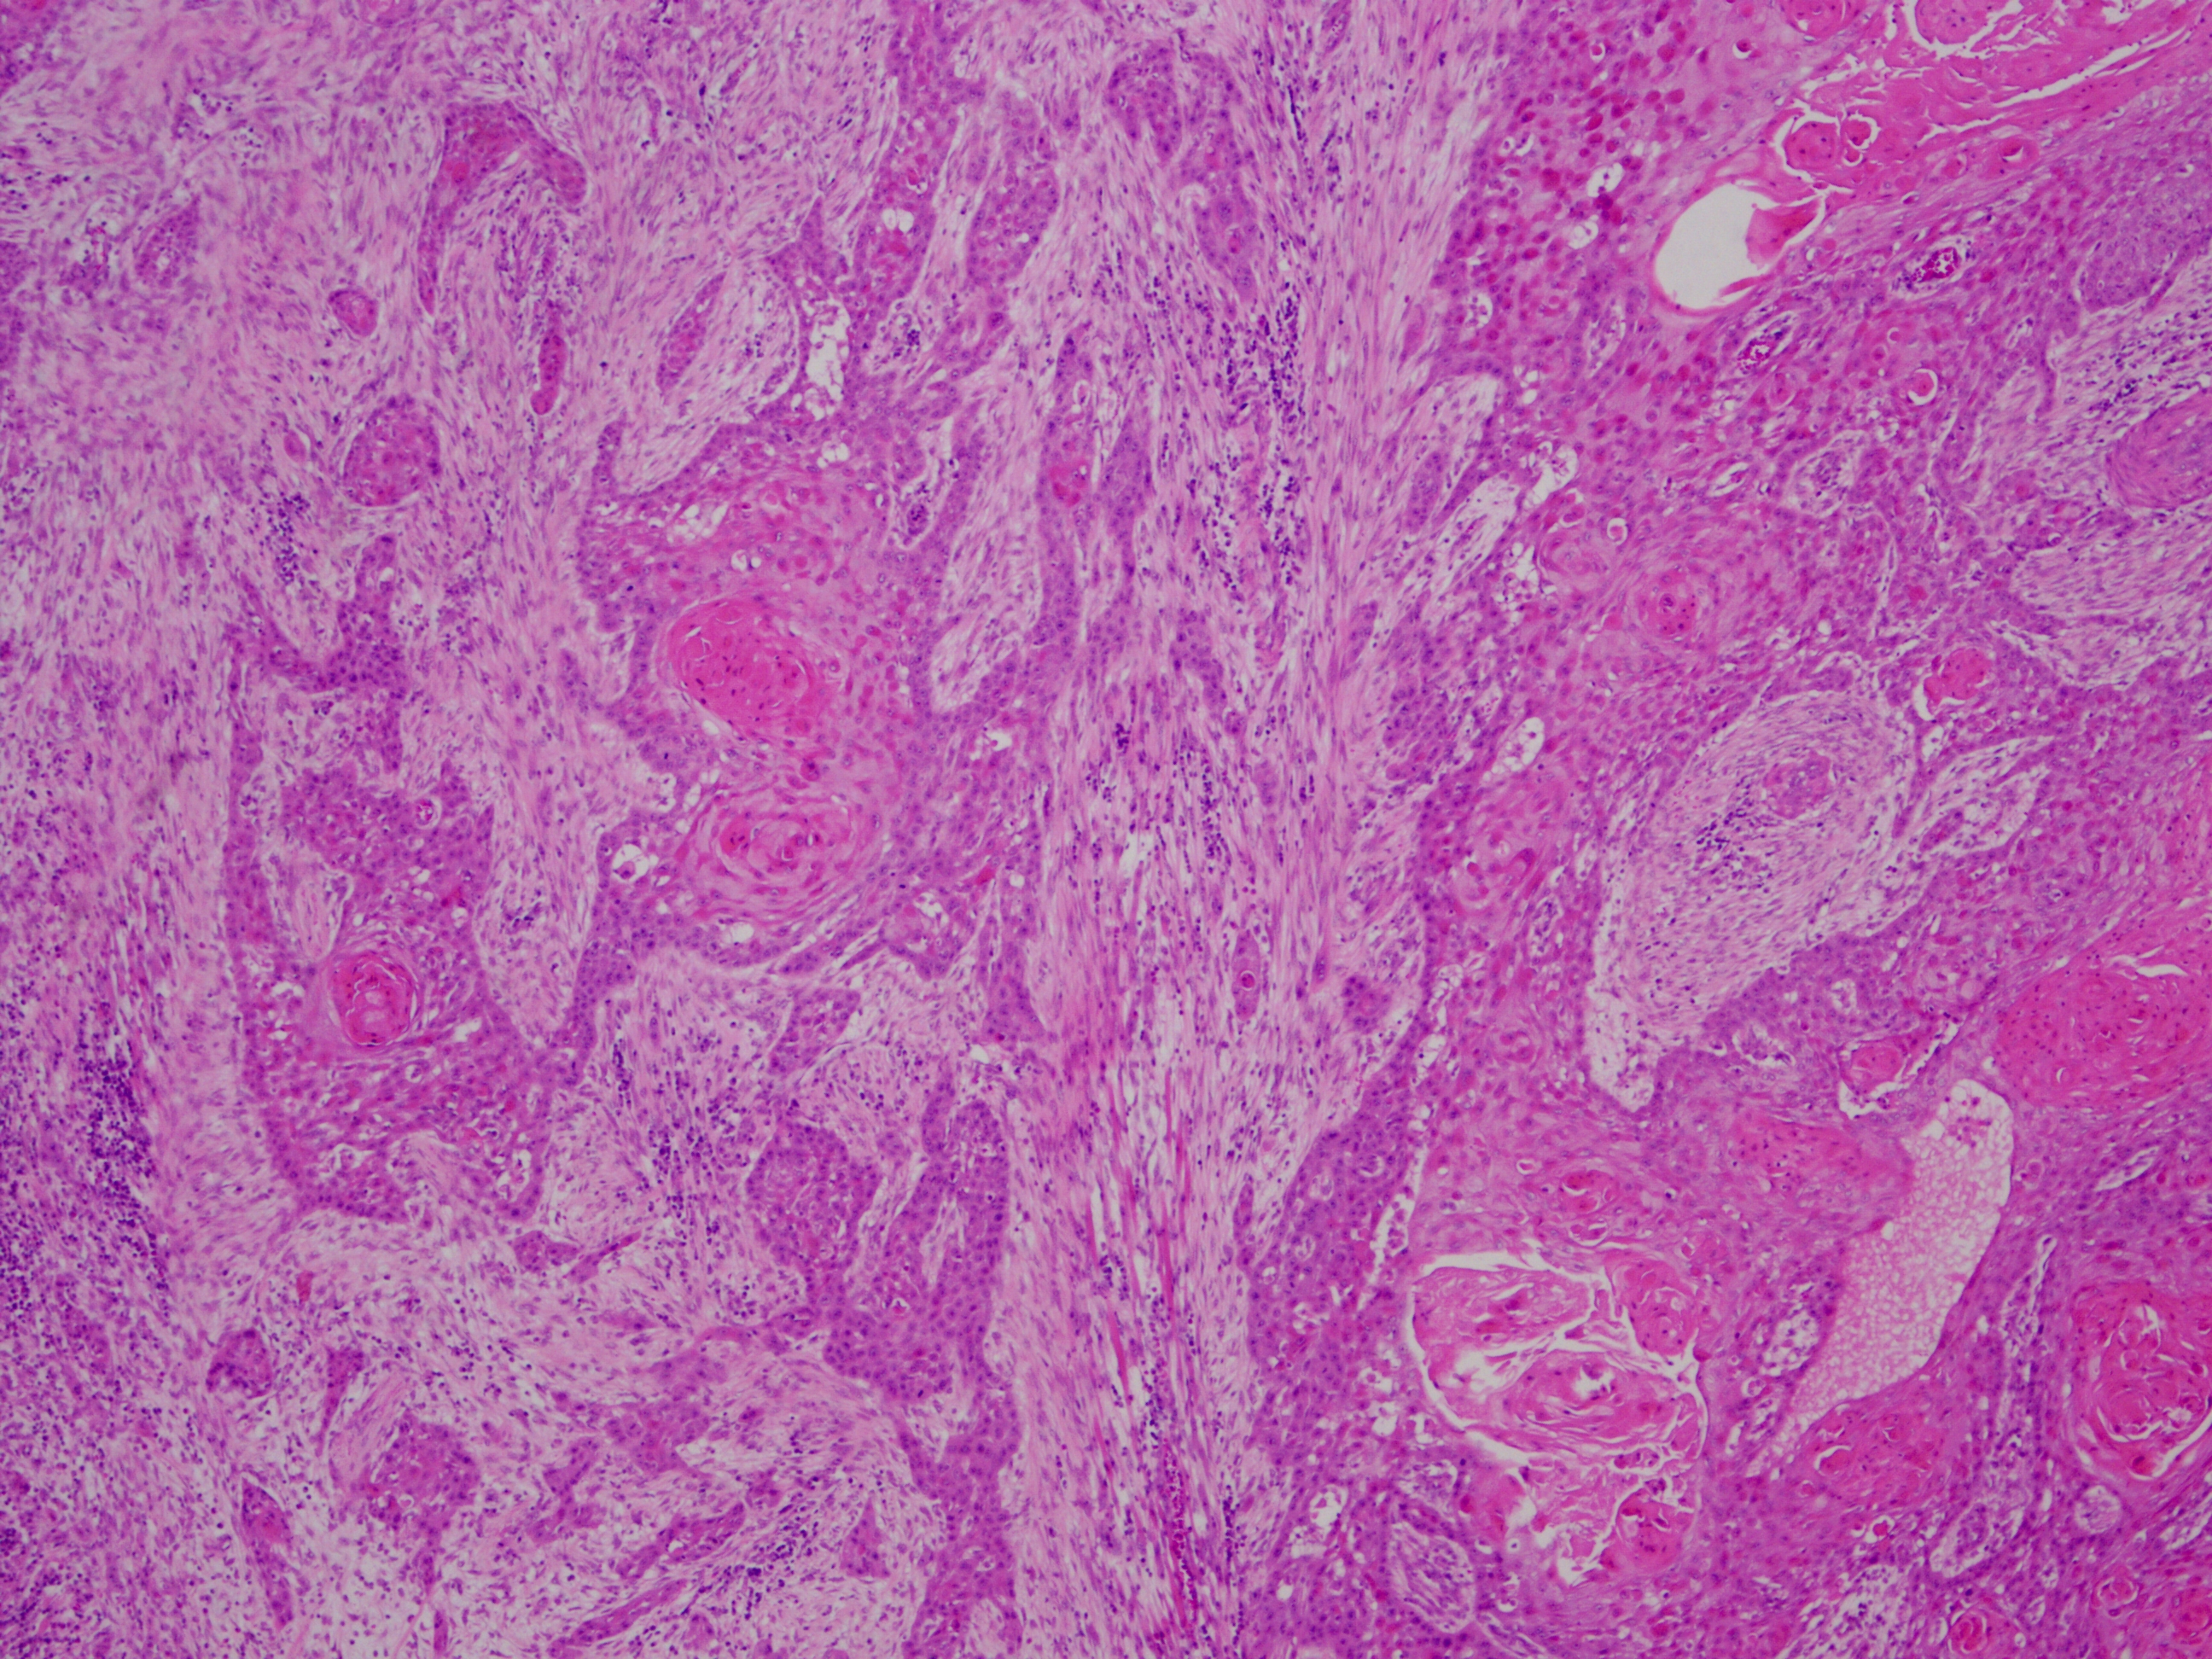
Image 1: H&E stain, ×40.
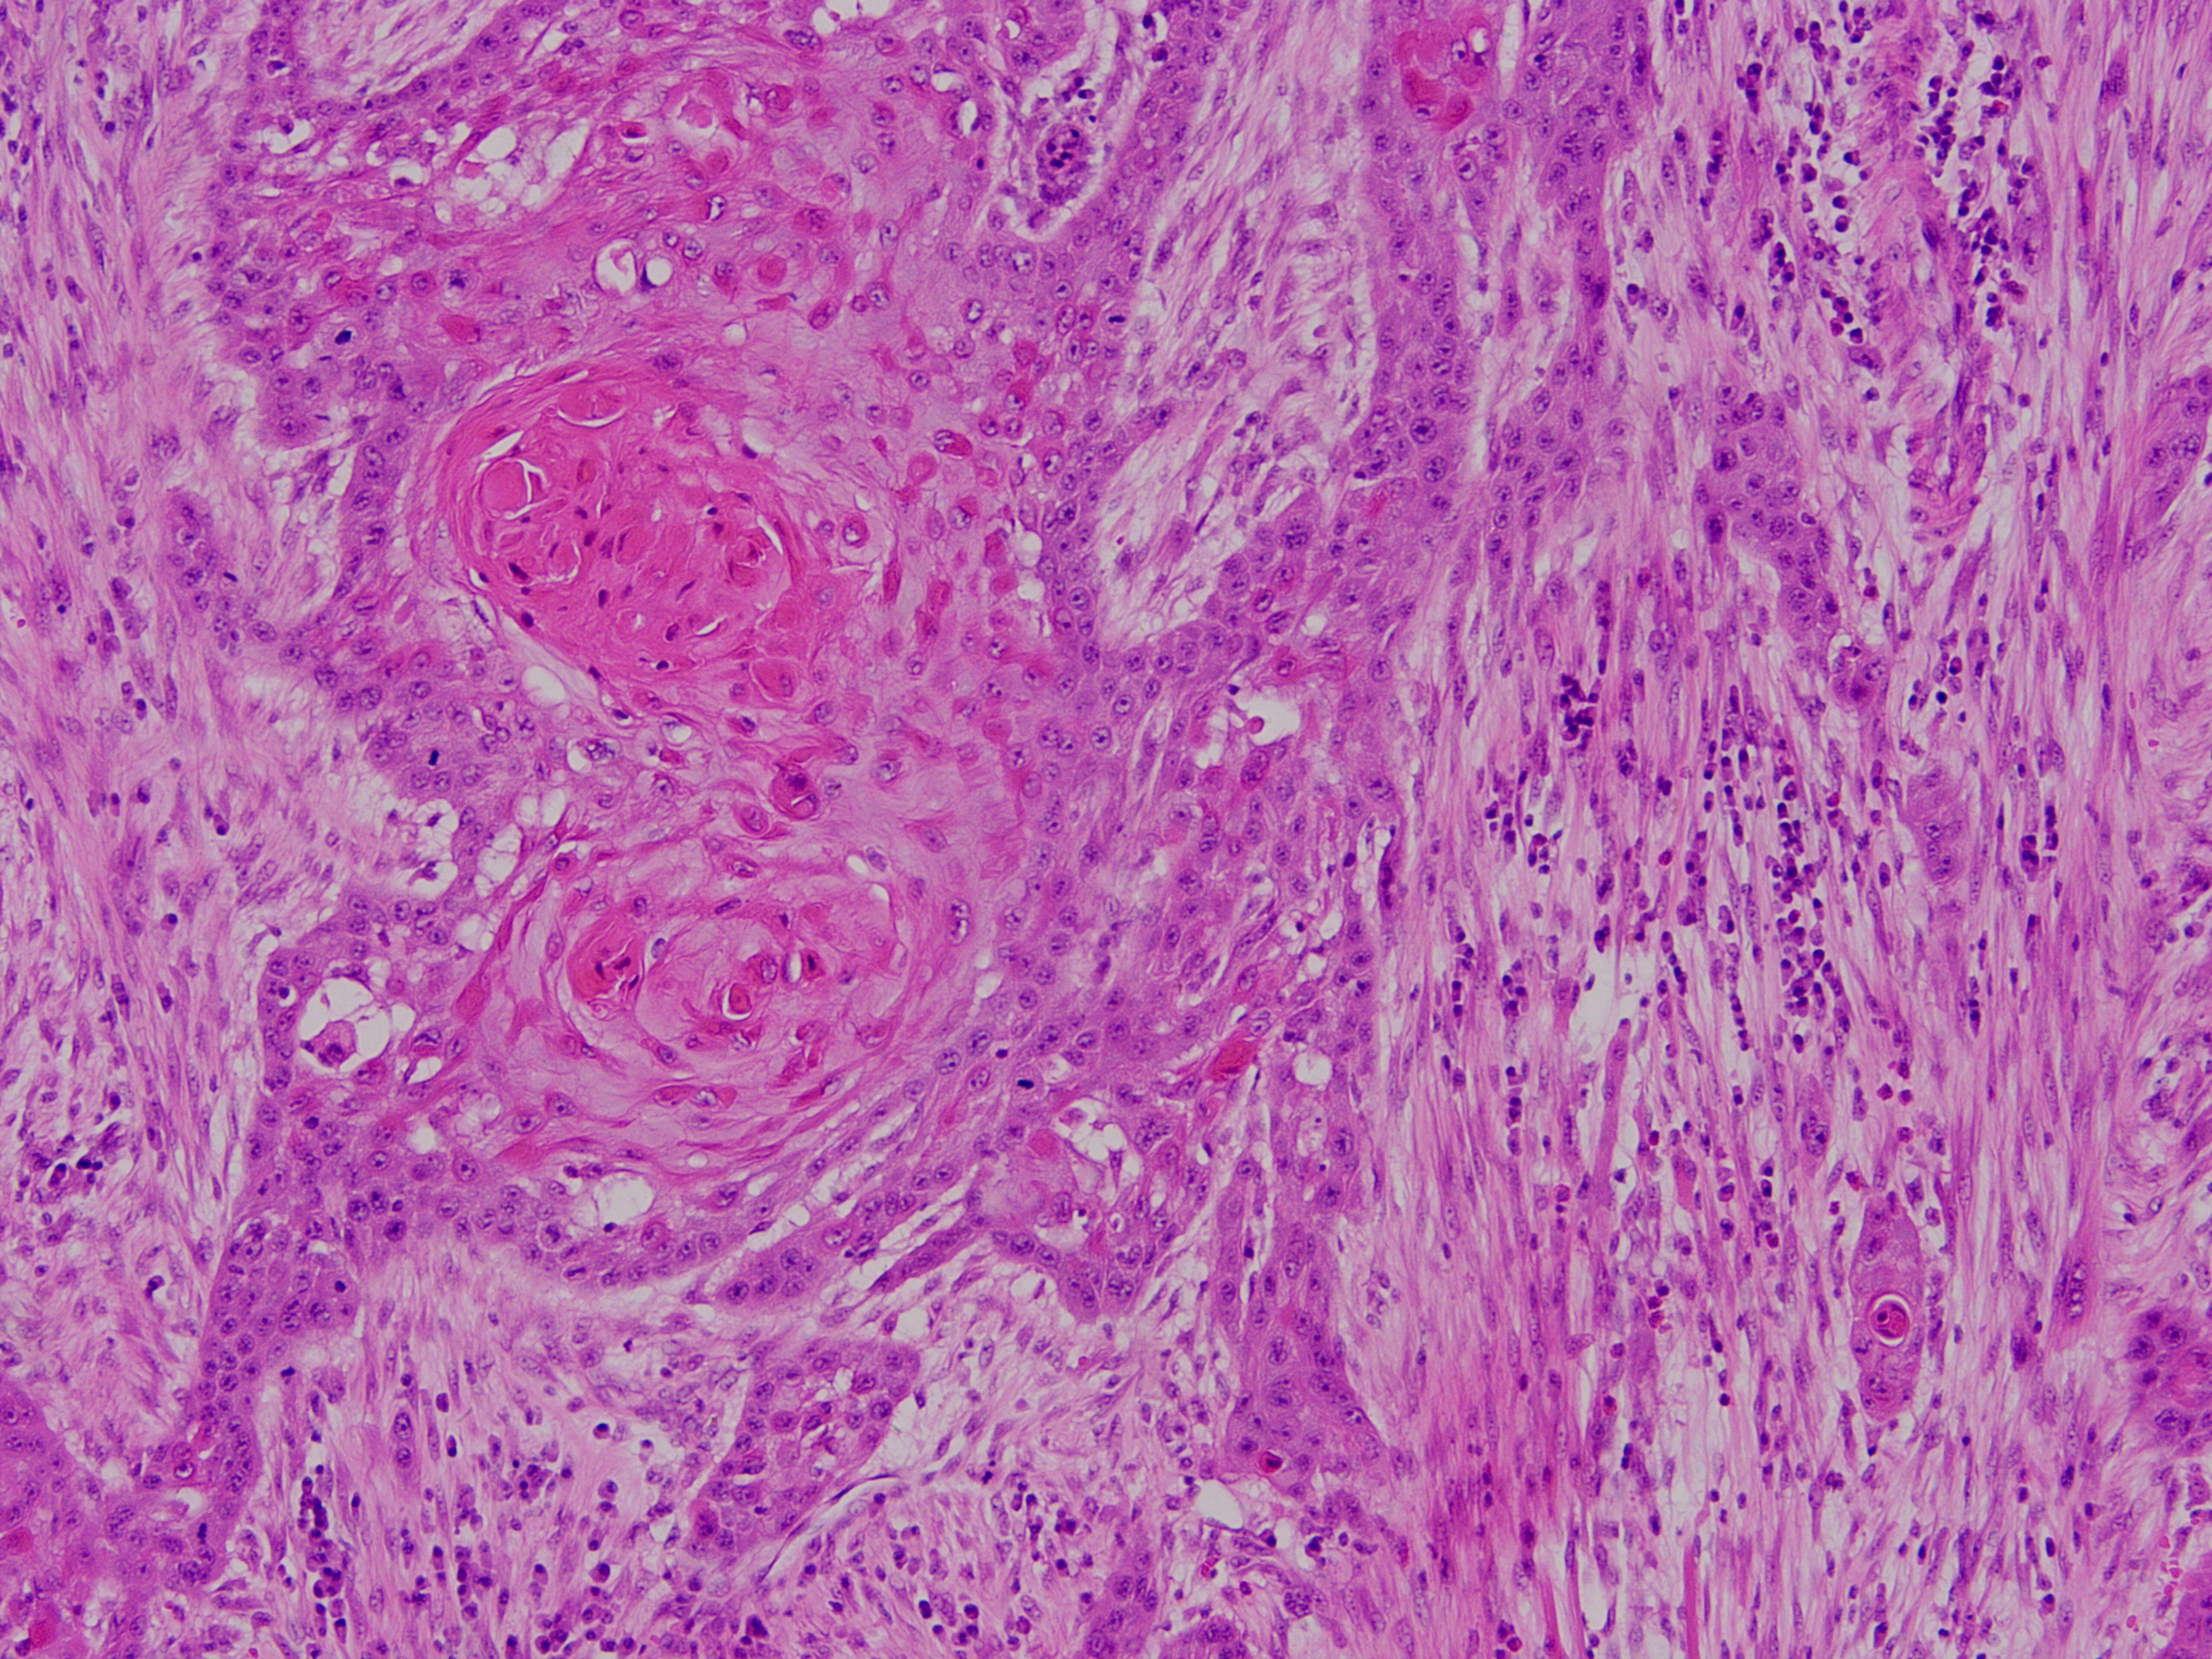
Image 2: H&E stain, ×100.
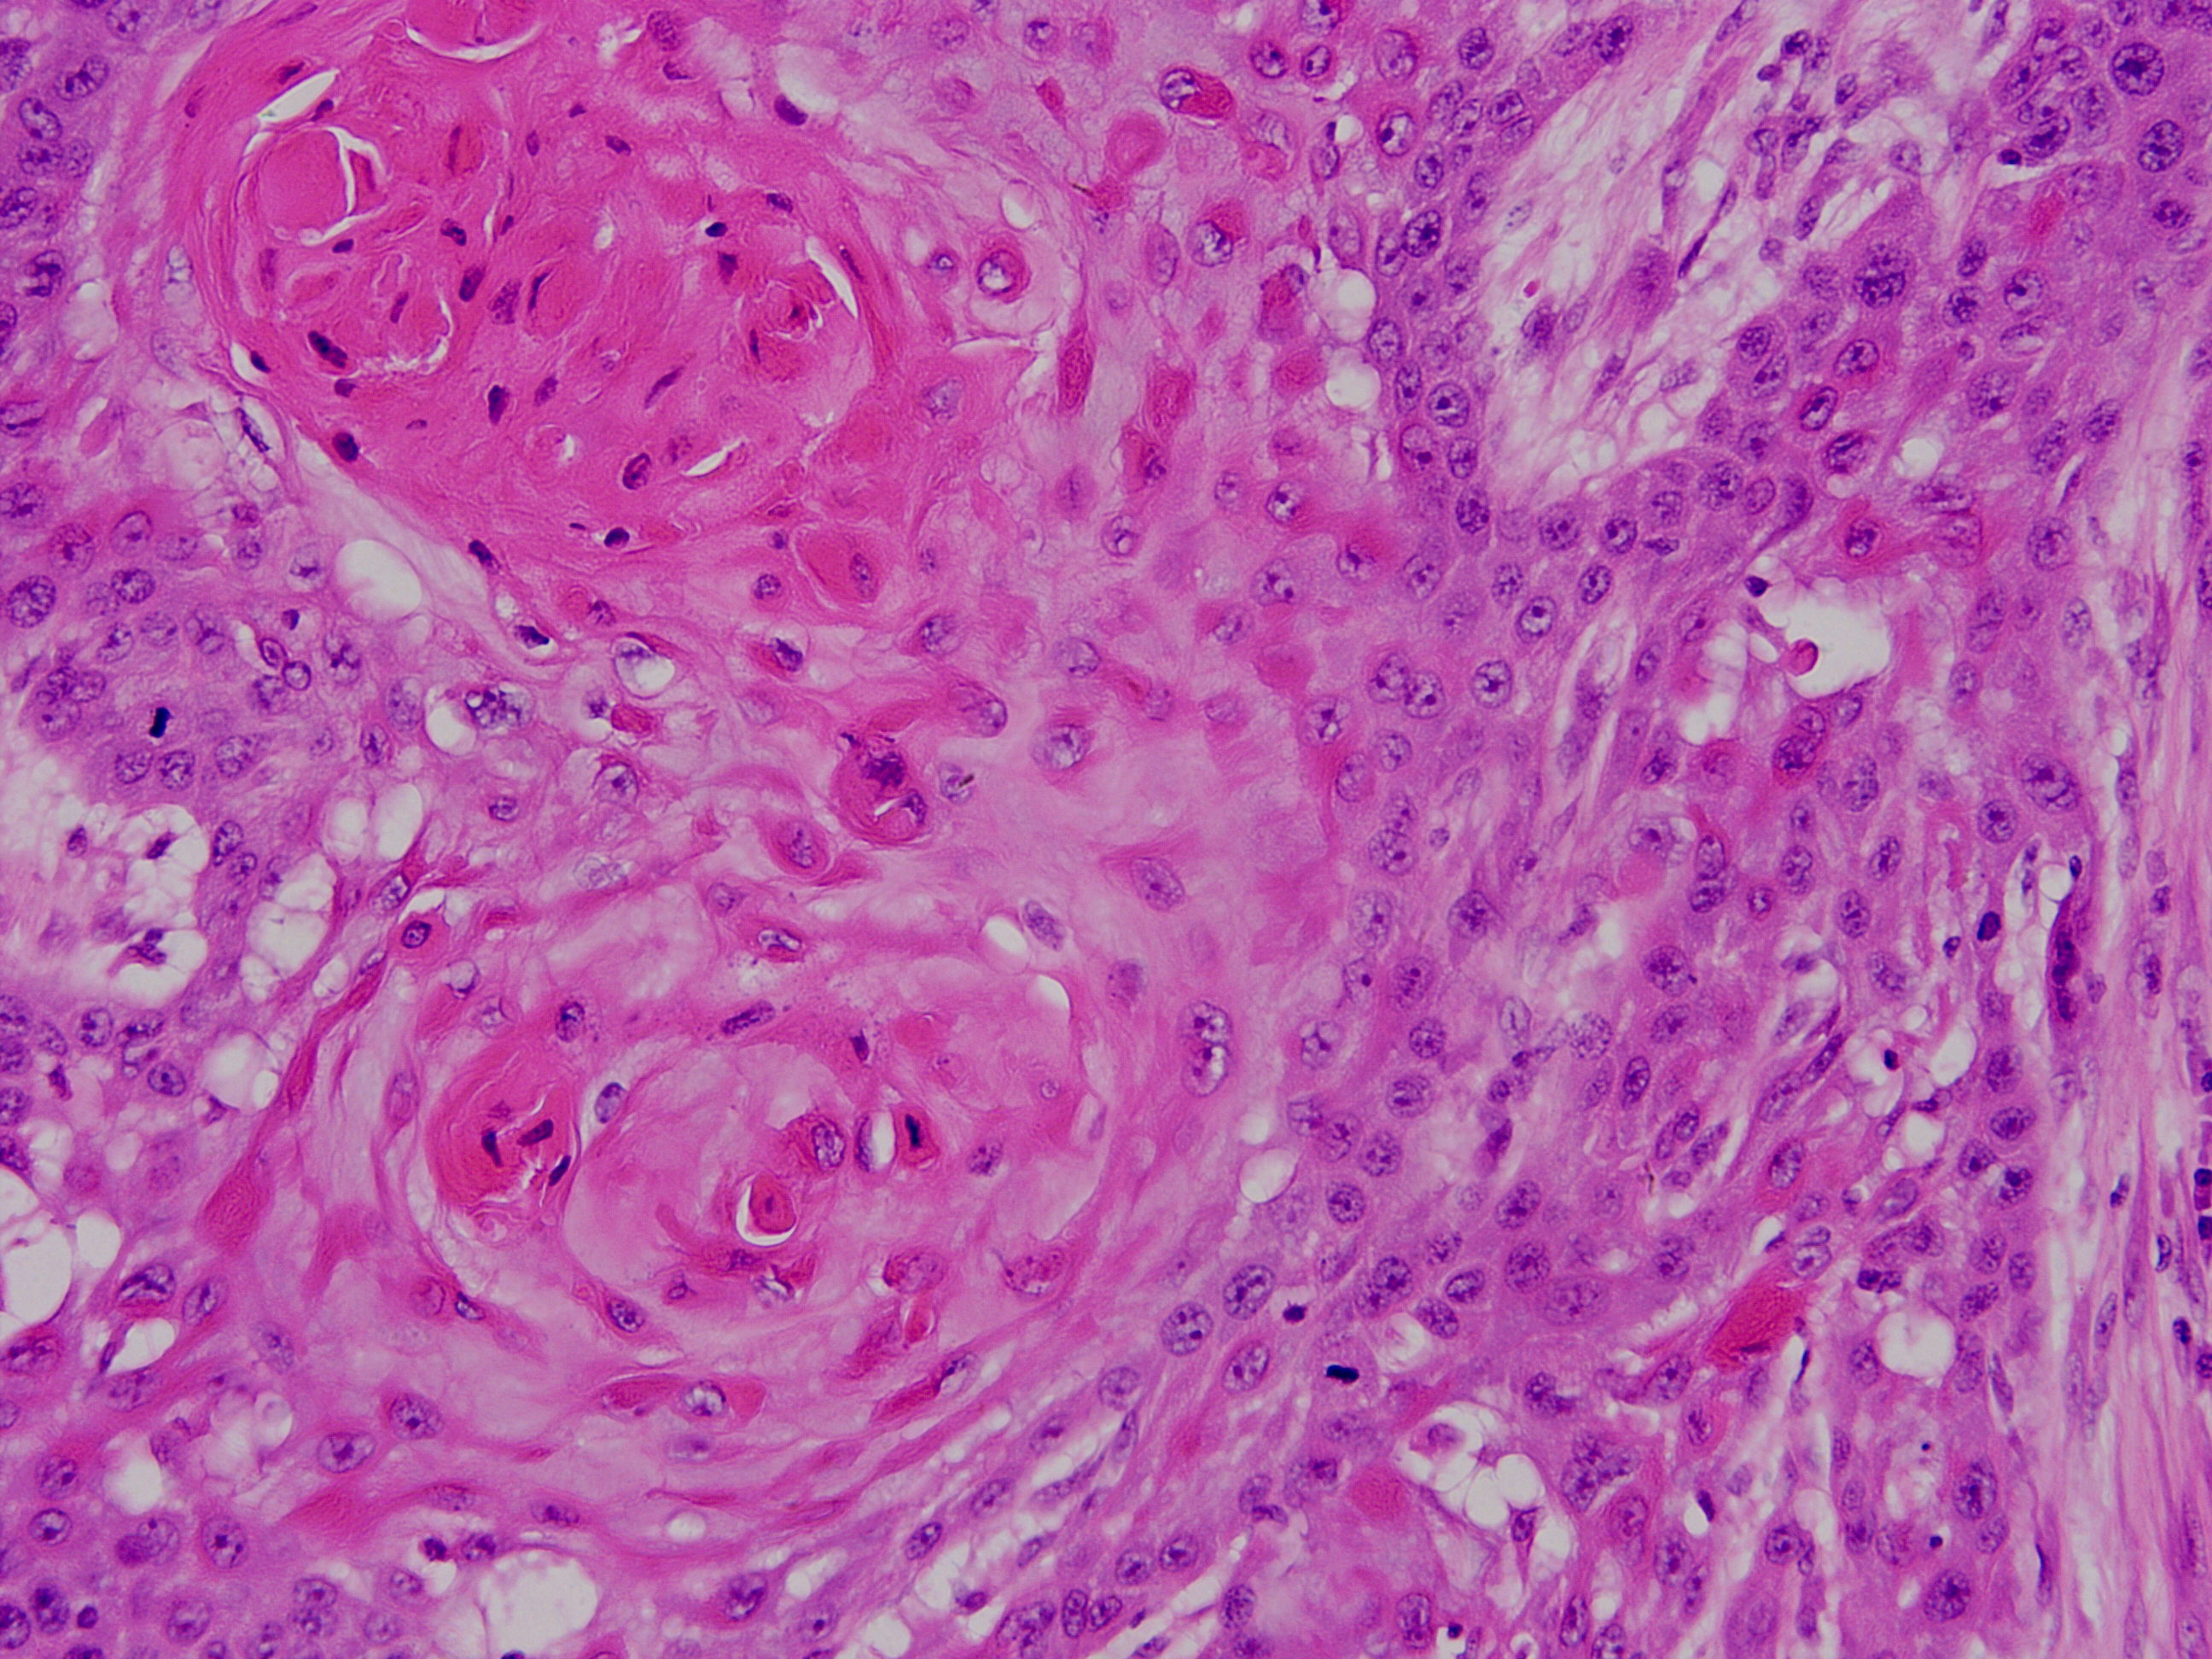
Image 3: H&E stain, ×200.
Paraffin section from the tongue, H&E: three views of one area from the core of the tumor.
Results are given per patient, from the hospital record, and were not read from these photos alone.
{"diagnosis": "oral squamous cell carcinoma", "differentiation": "moderately differentiated", "recorded_in_chart": {"perineural_invasion": false, "vascular_invasion": false, "lymph_node_metastasis": true, "resection_margin": "negative"}}